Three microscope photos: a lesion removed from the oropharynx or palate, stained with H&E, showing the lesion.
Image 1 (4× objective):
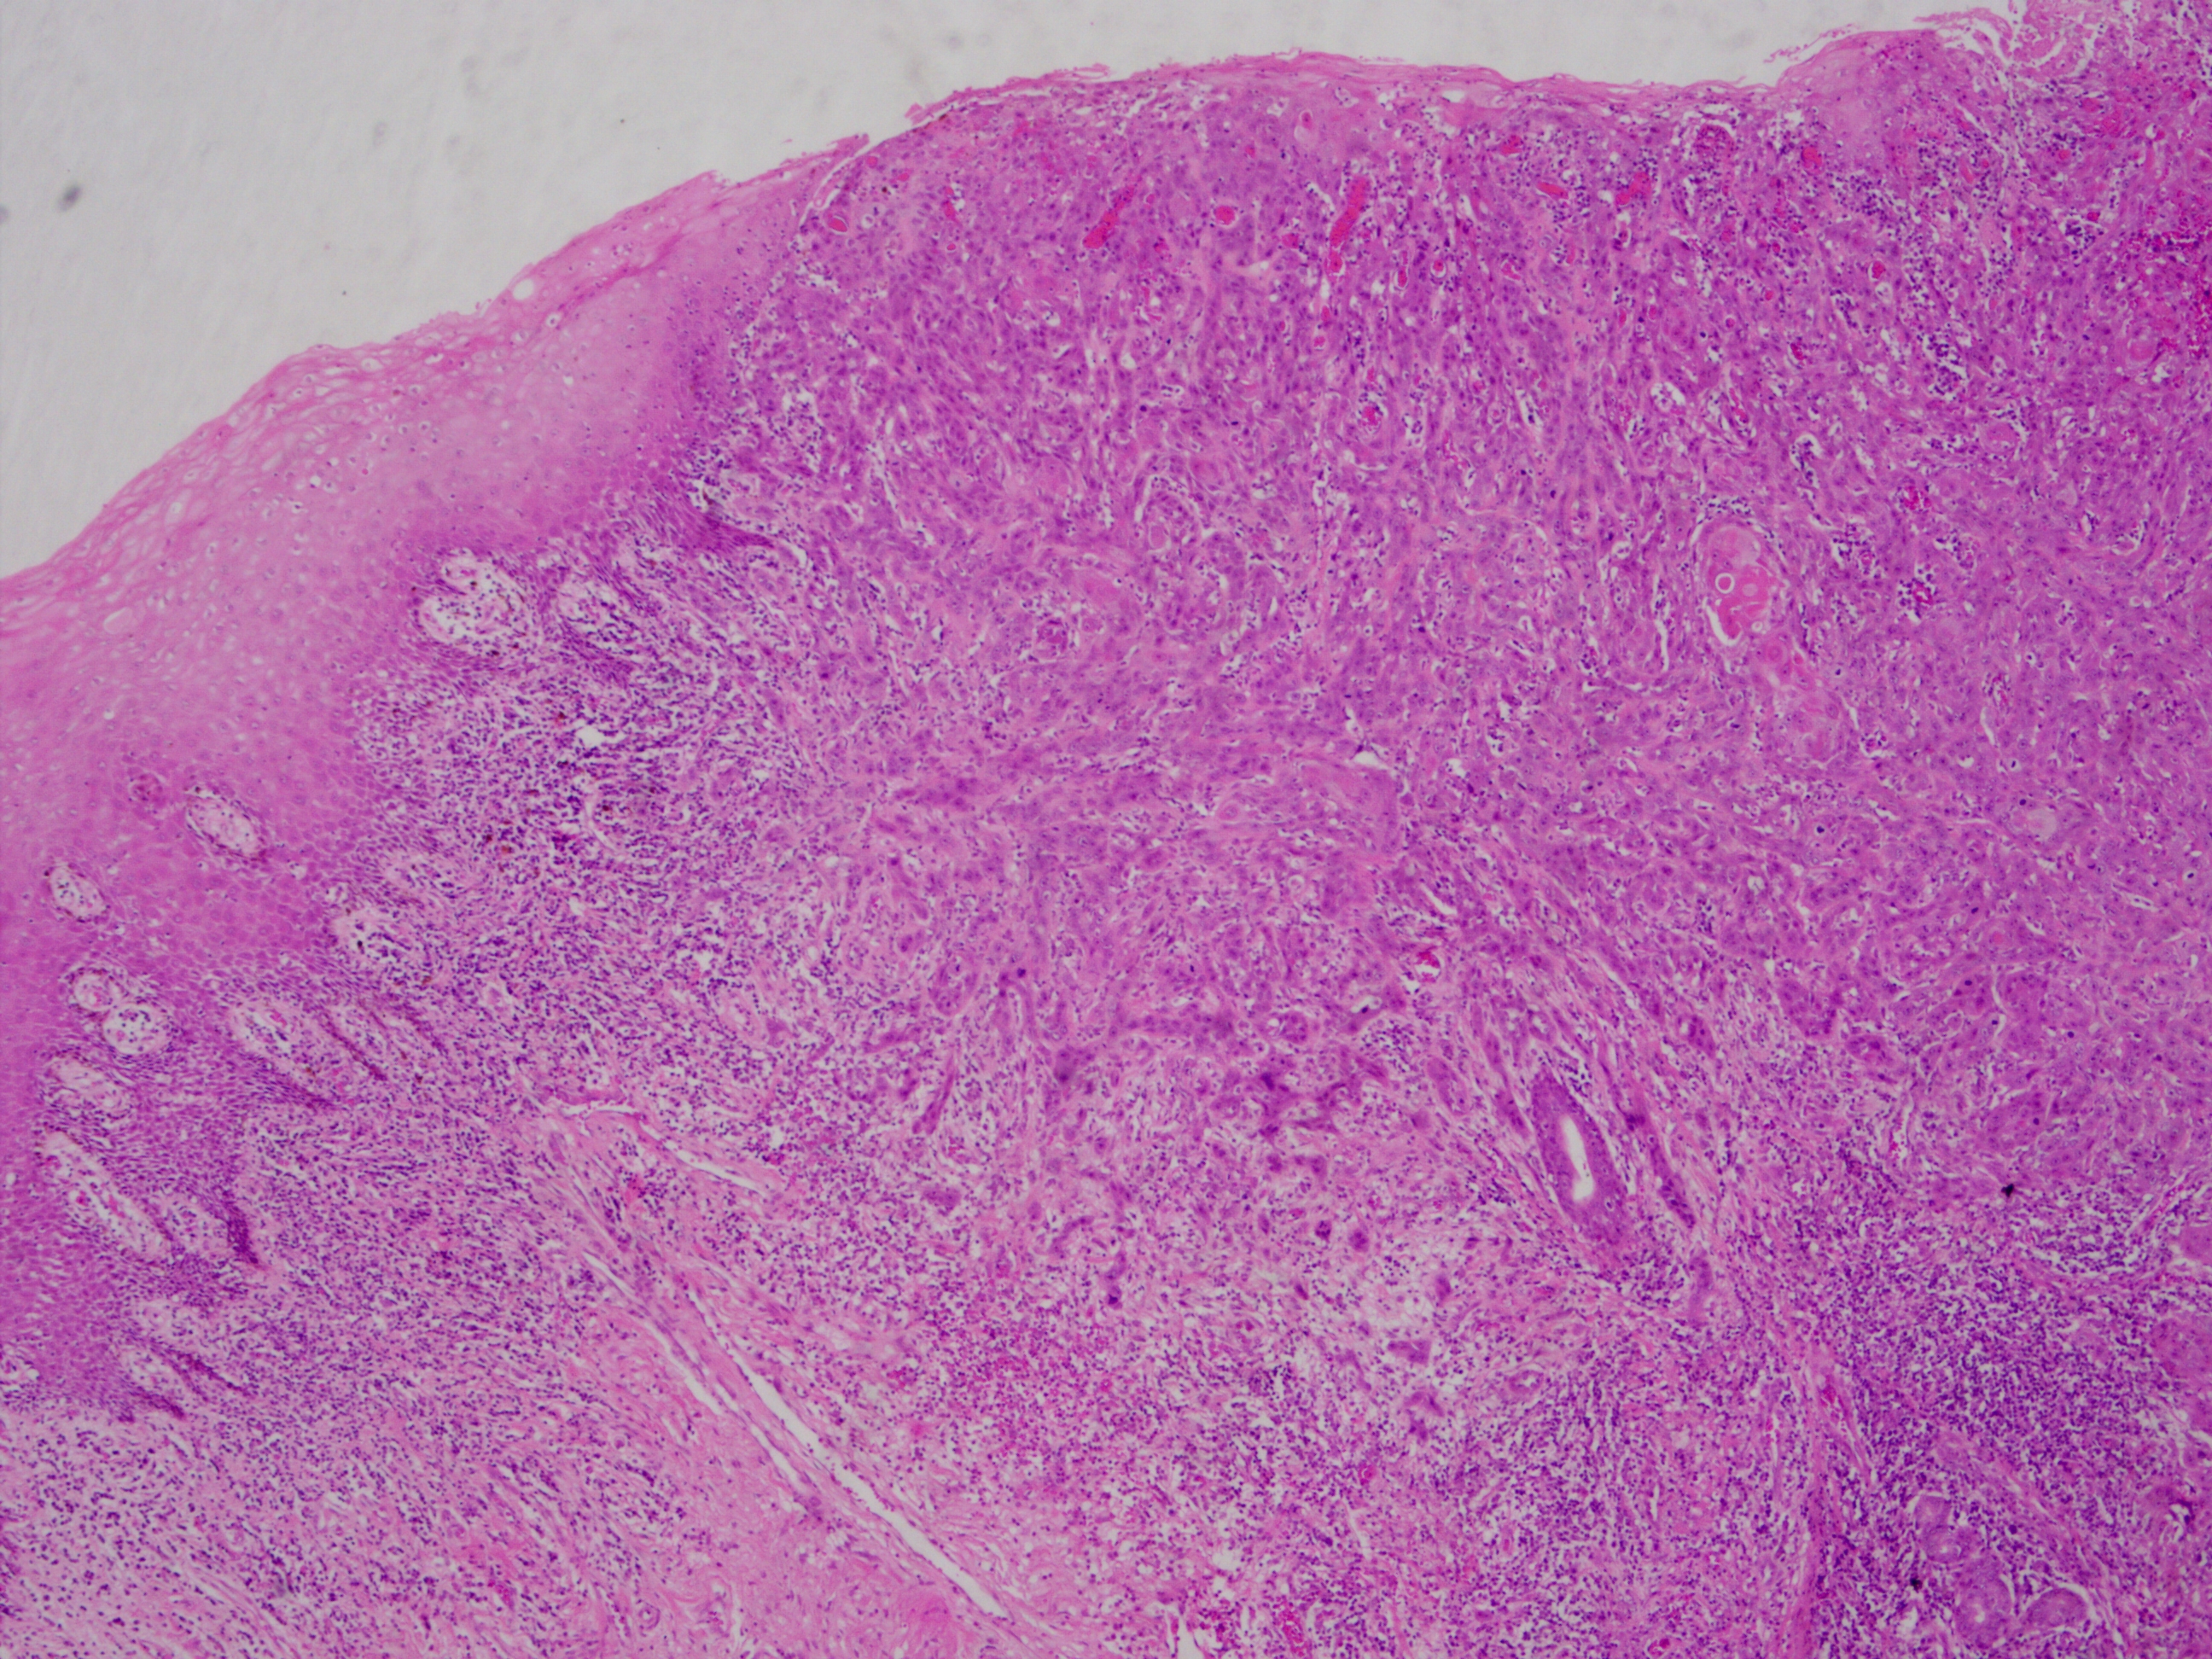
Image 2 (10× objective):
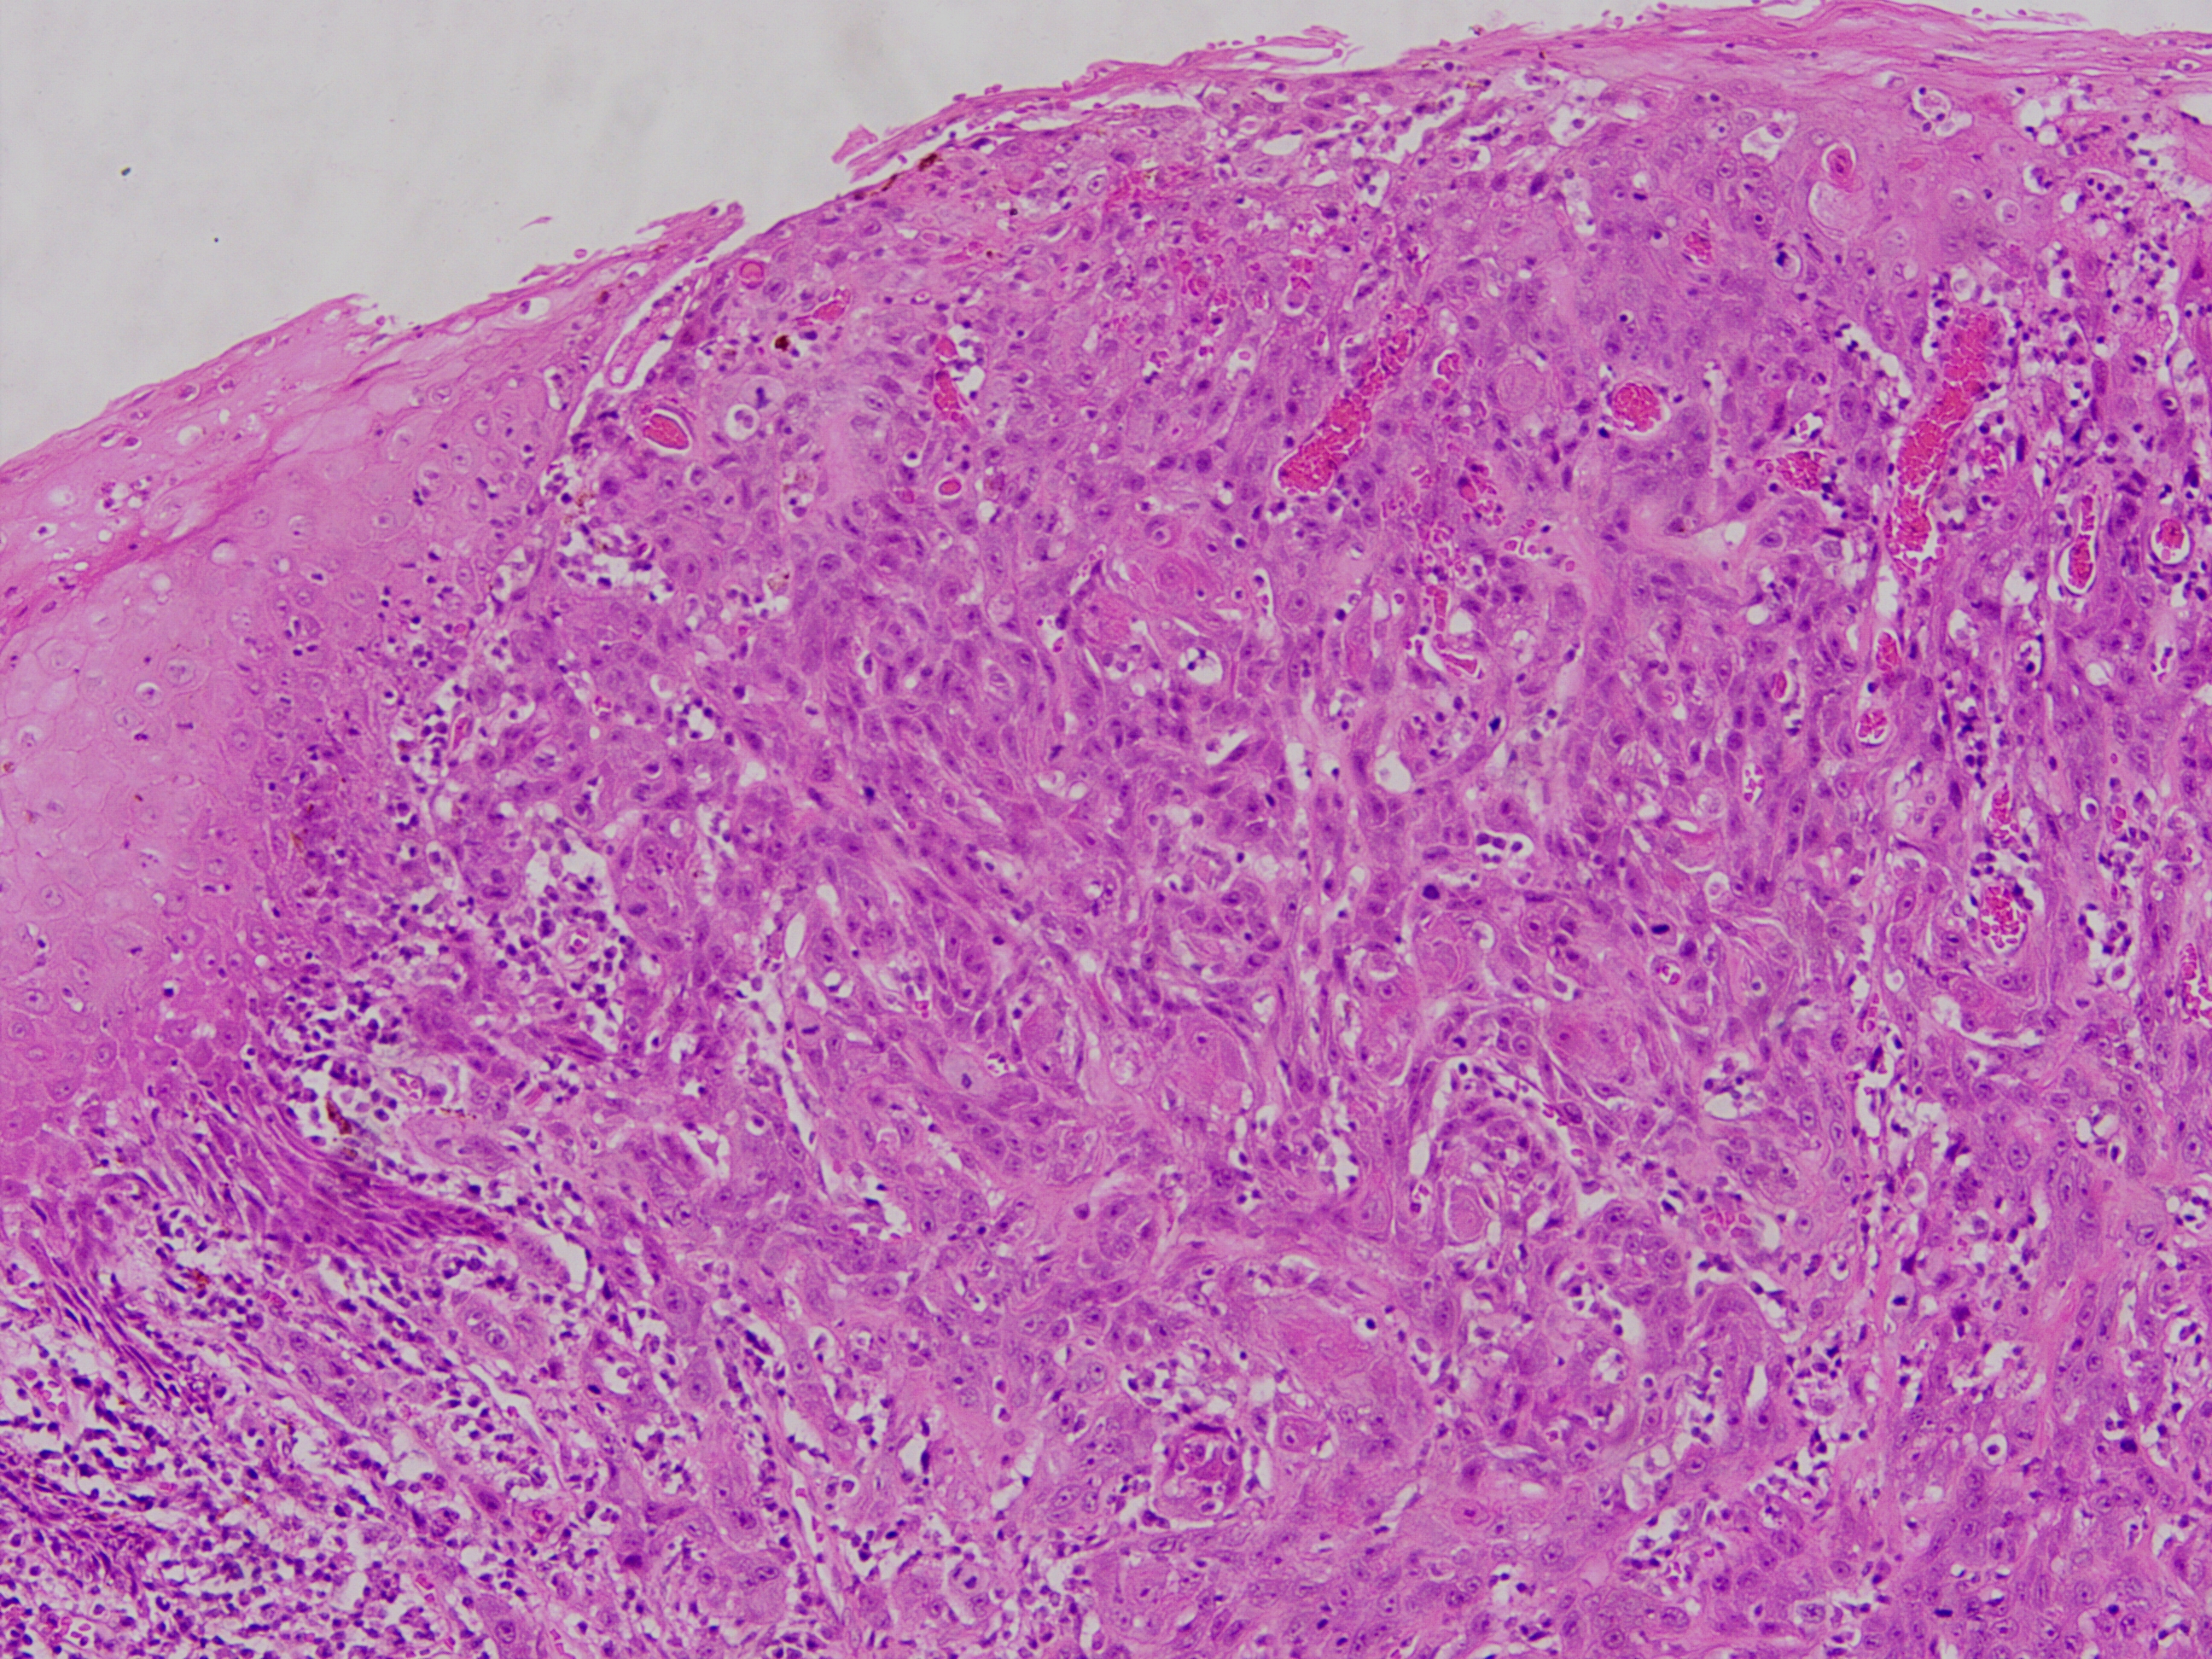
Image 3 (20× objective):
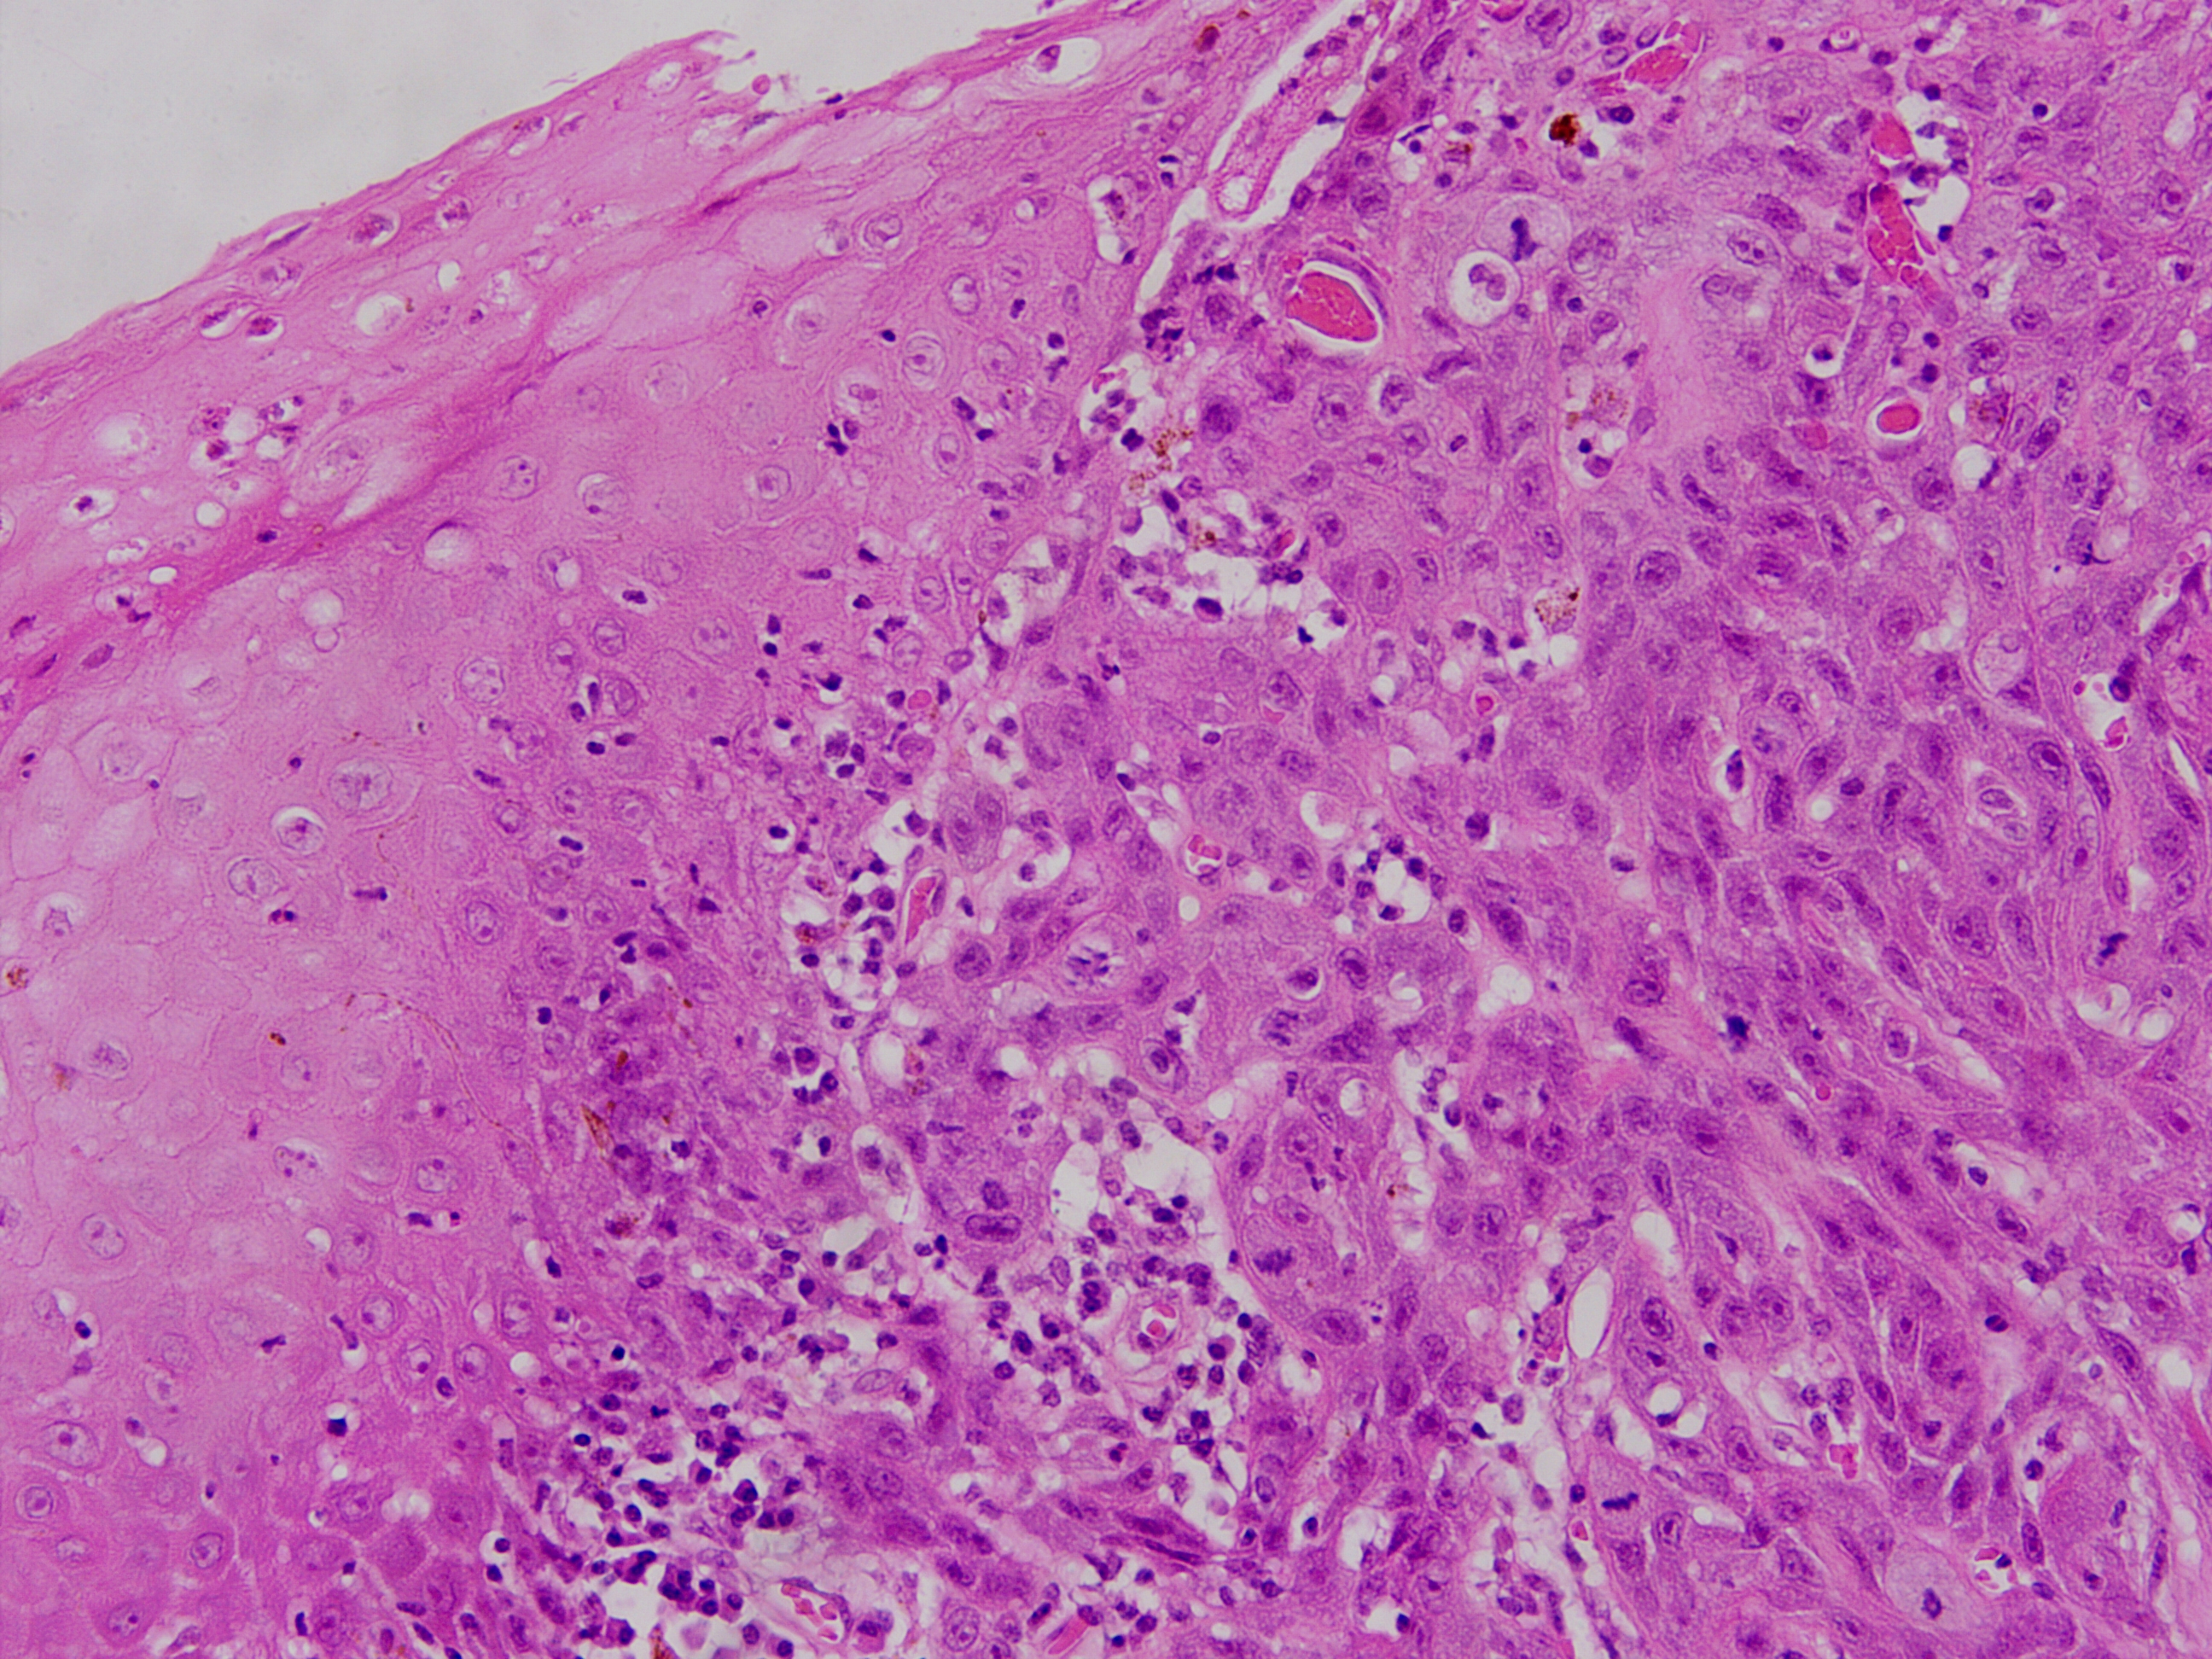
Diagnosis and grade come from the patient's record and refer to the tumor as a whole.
Pathology gave a diagnosis of well differentiated squamous cell carcinoma (G1).